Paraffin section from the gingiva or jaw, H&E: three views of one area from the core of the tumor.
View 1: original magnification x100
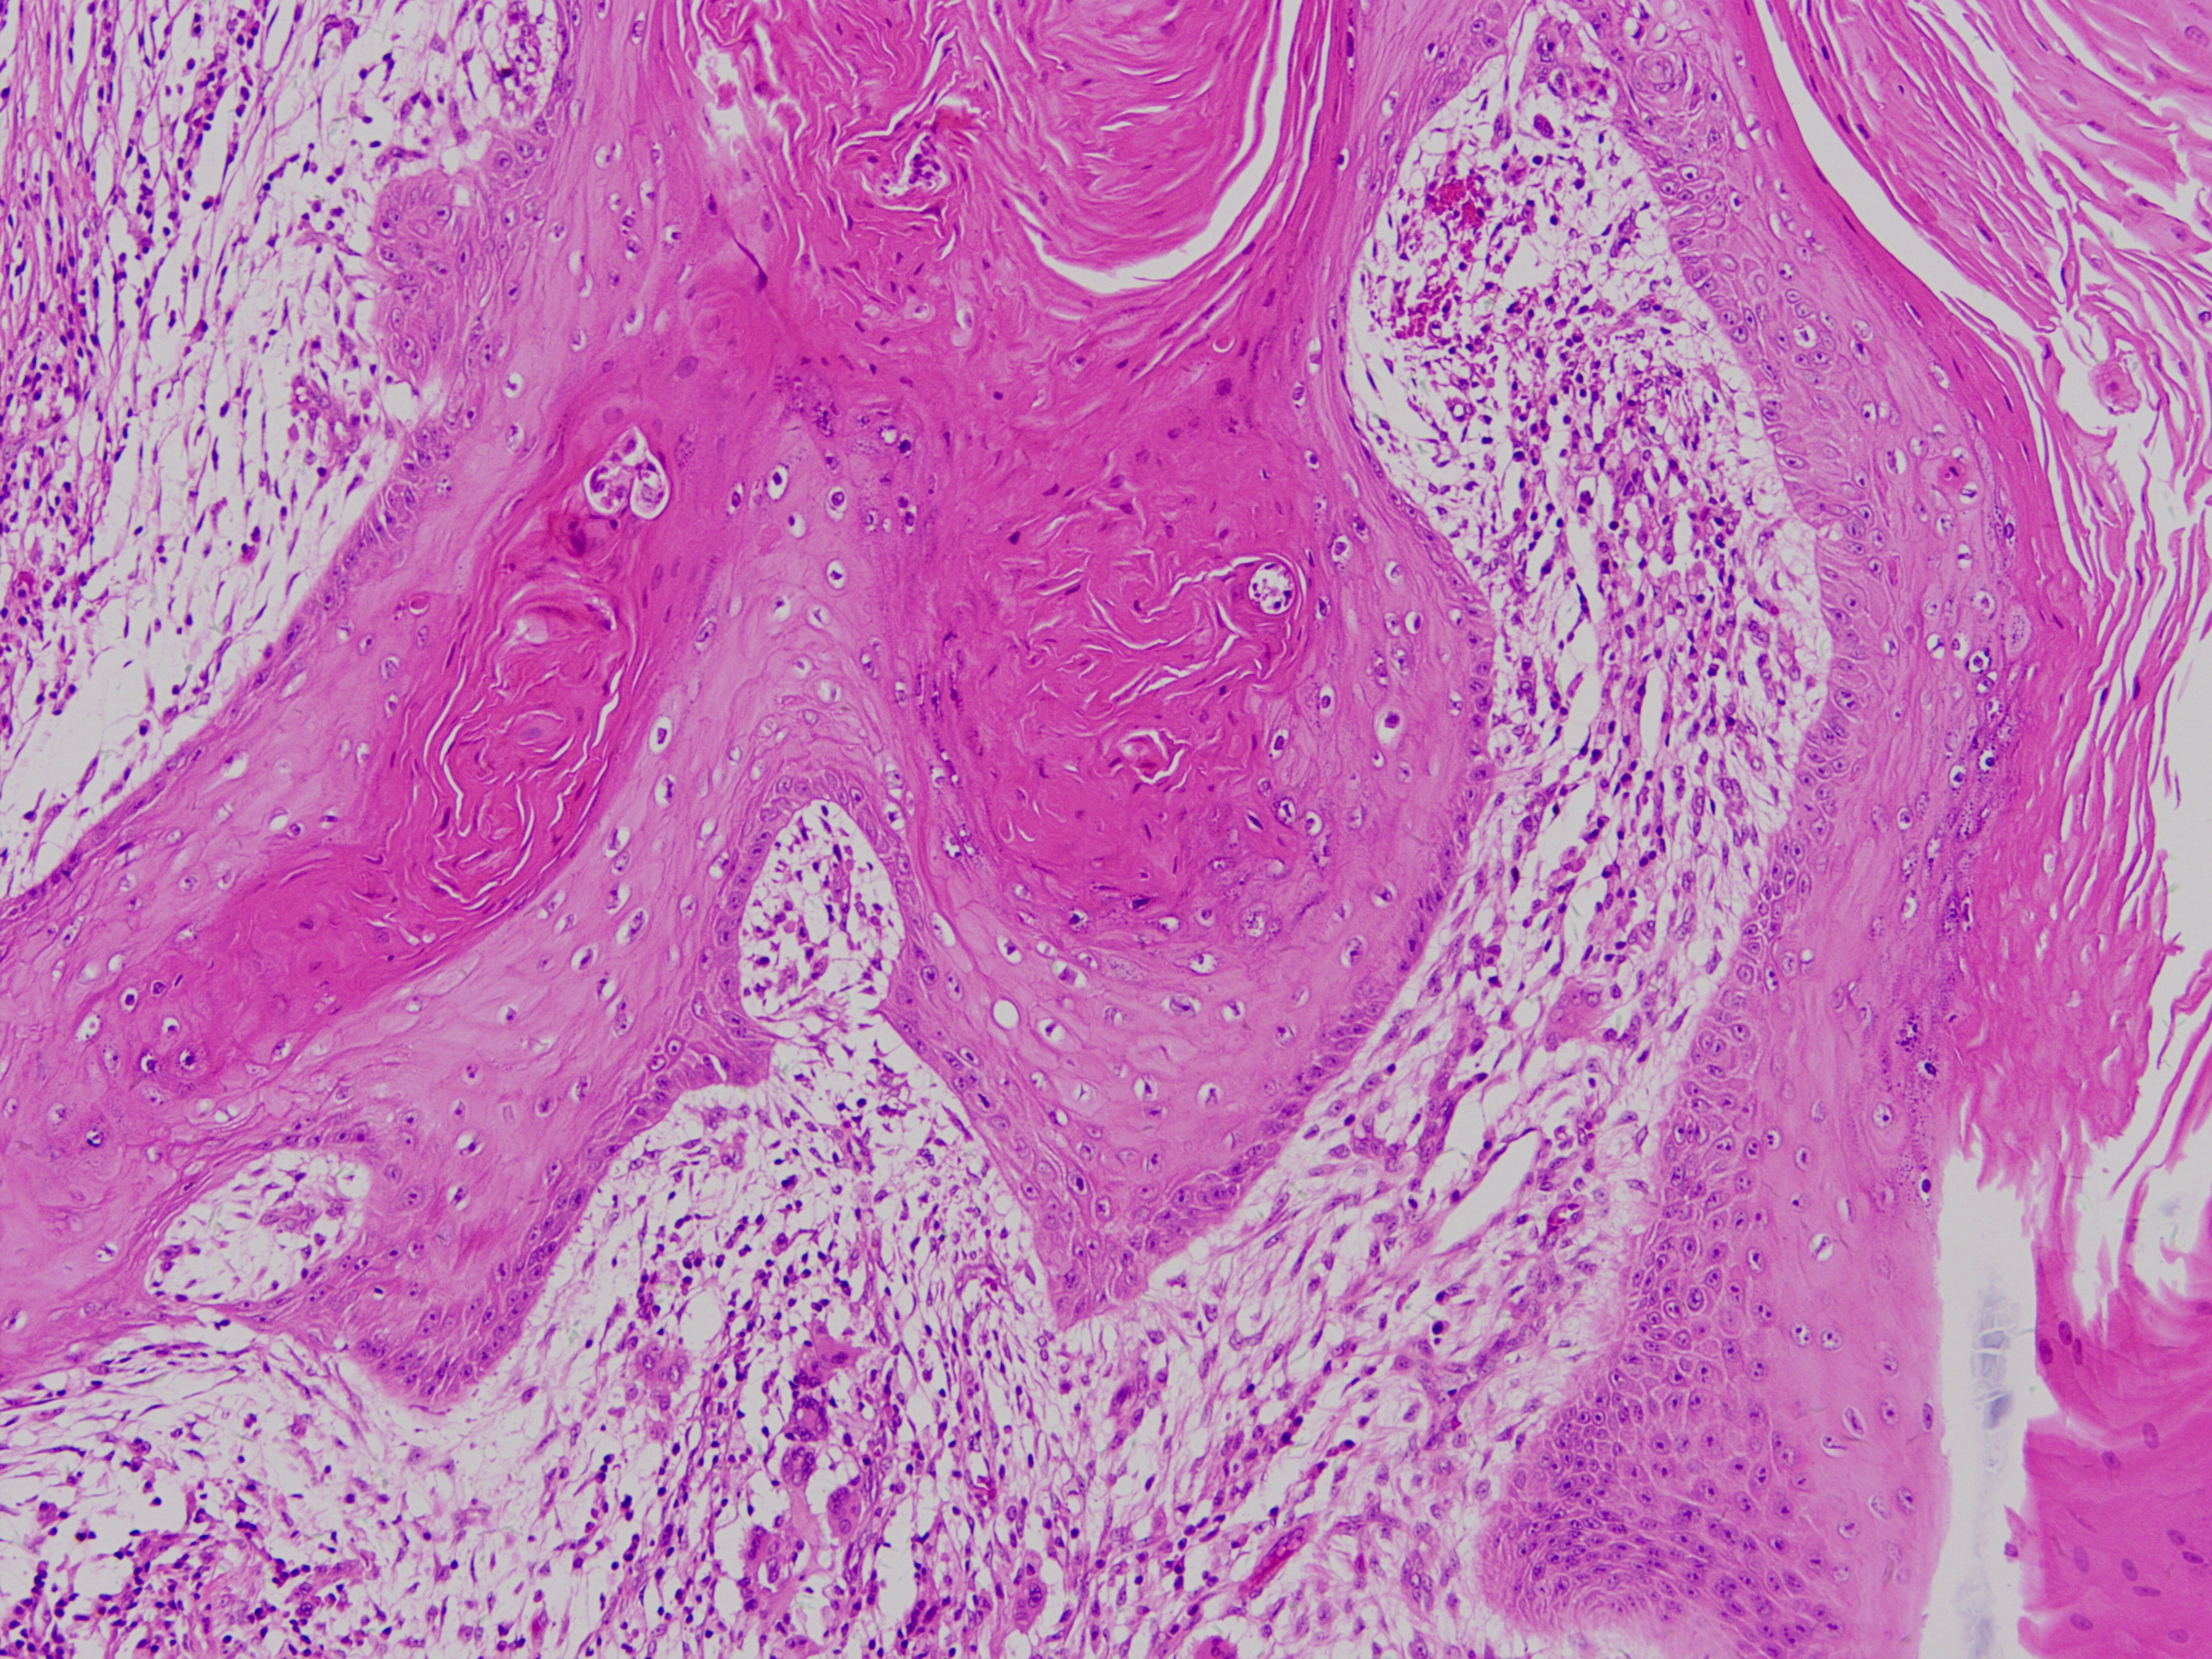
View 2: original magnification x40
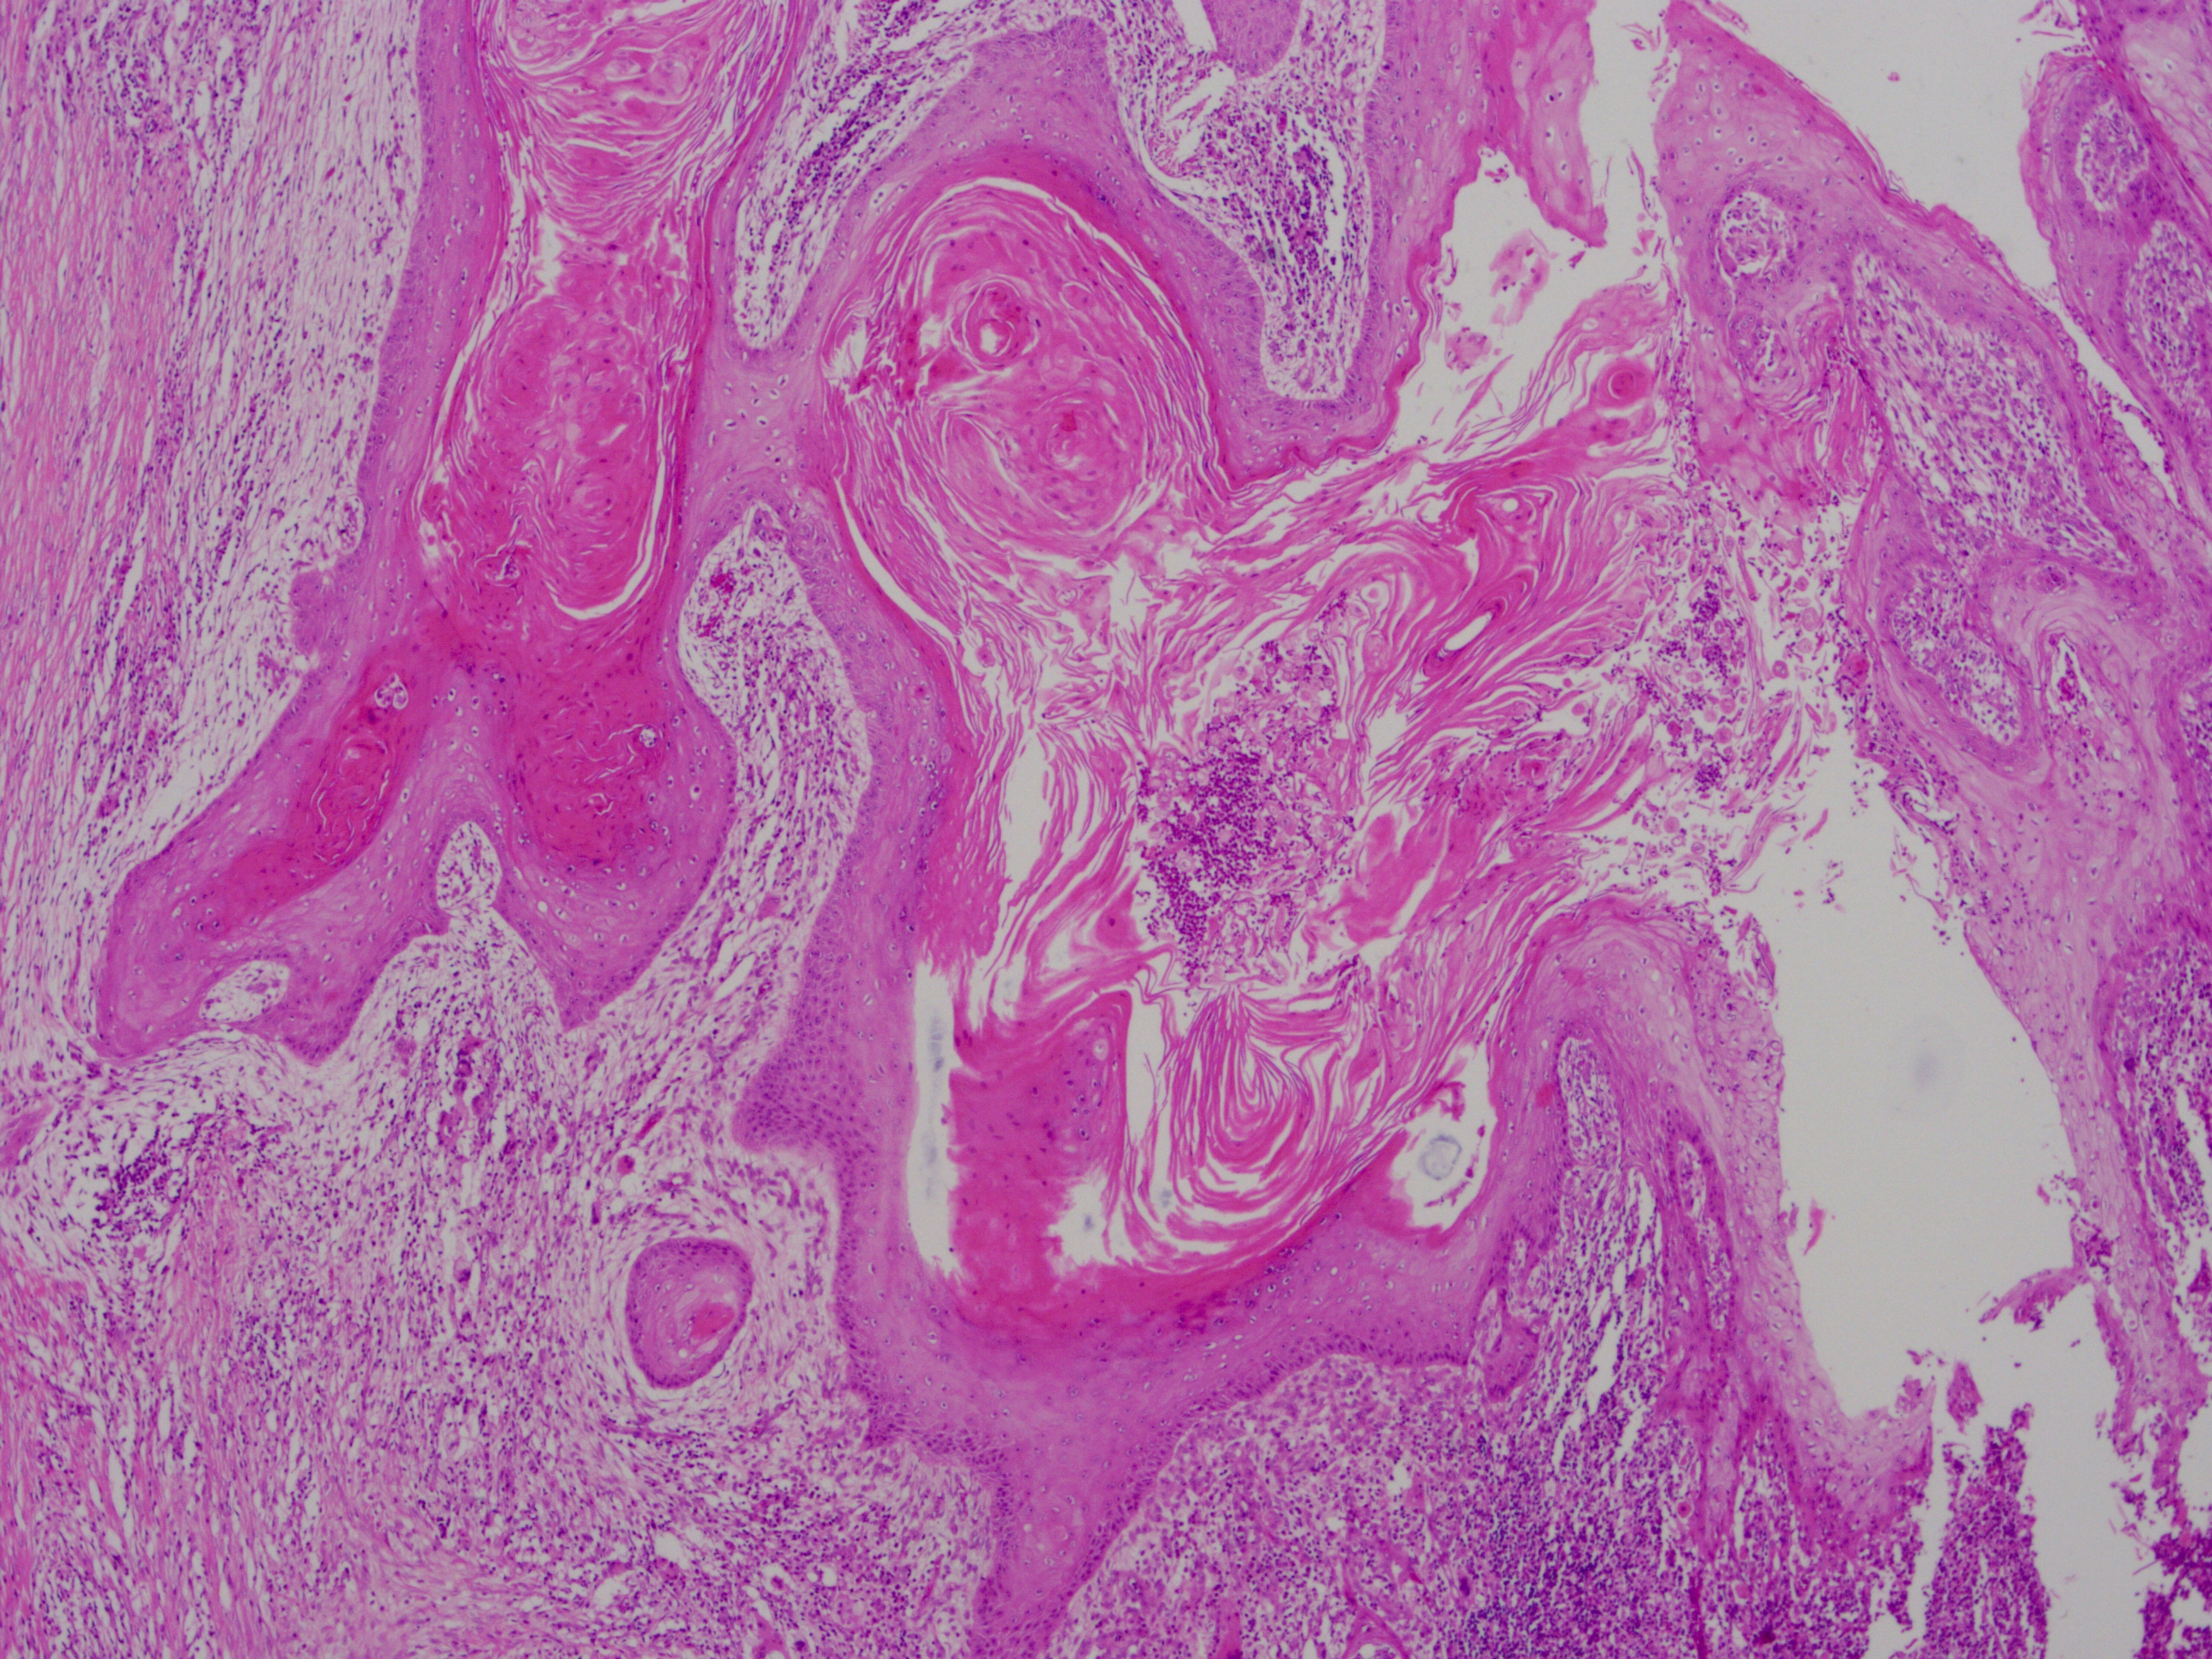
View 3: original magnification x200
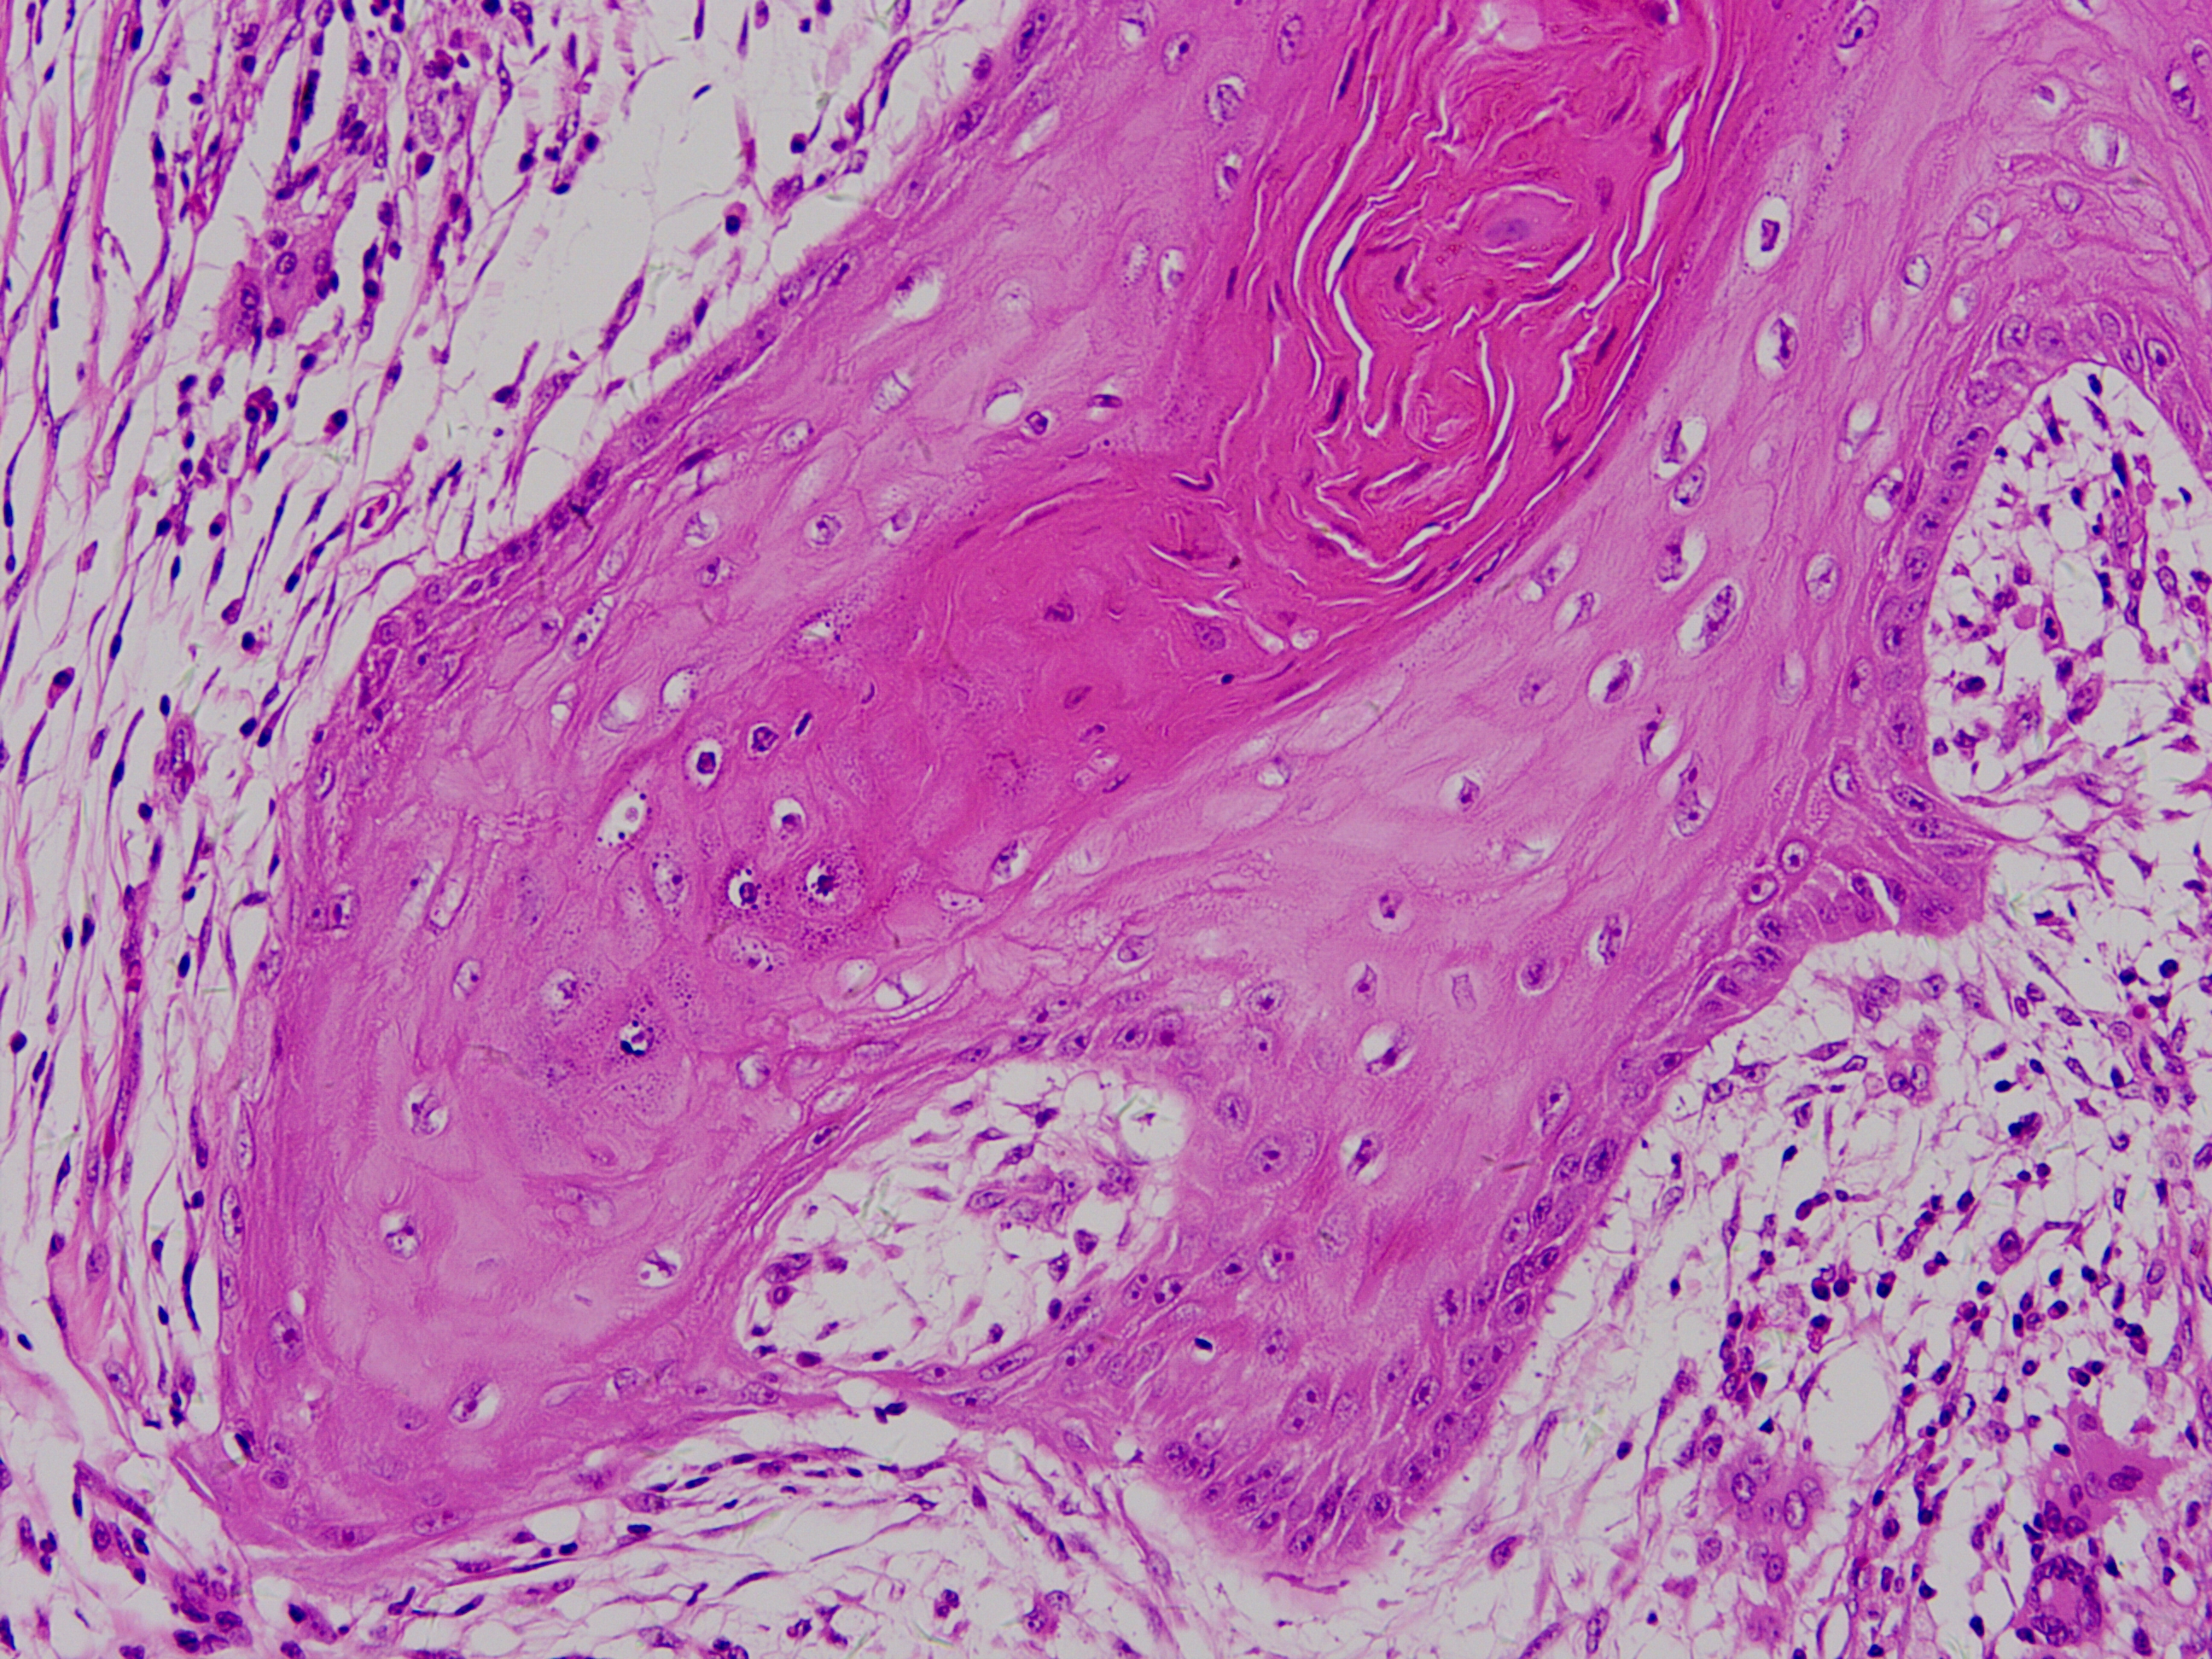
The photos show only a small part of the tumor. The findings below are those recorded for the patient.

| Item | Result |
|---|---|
| Diagnosis | oral squamous cell carcinoma |
| Differentiation | well differentiated |
| Vascular invasion | none recorded |
| Perineural invasion | none recorded |
| Regional lymph node metastasis | none recorded |
| Surgical margin | clear of tumor |